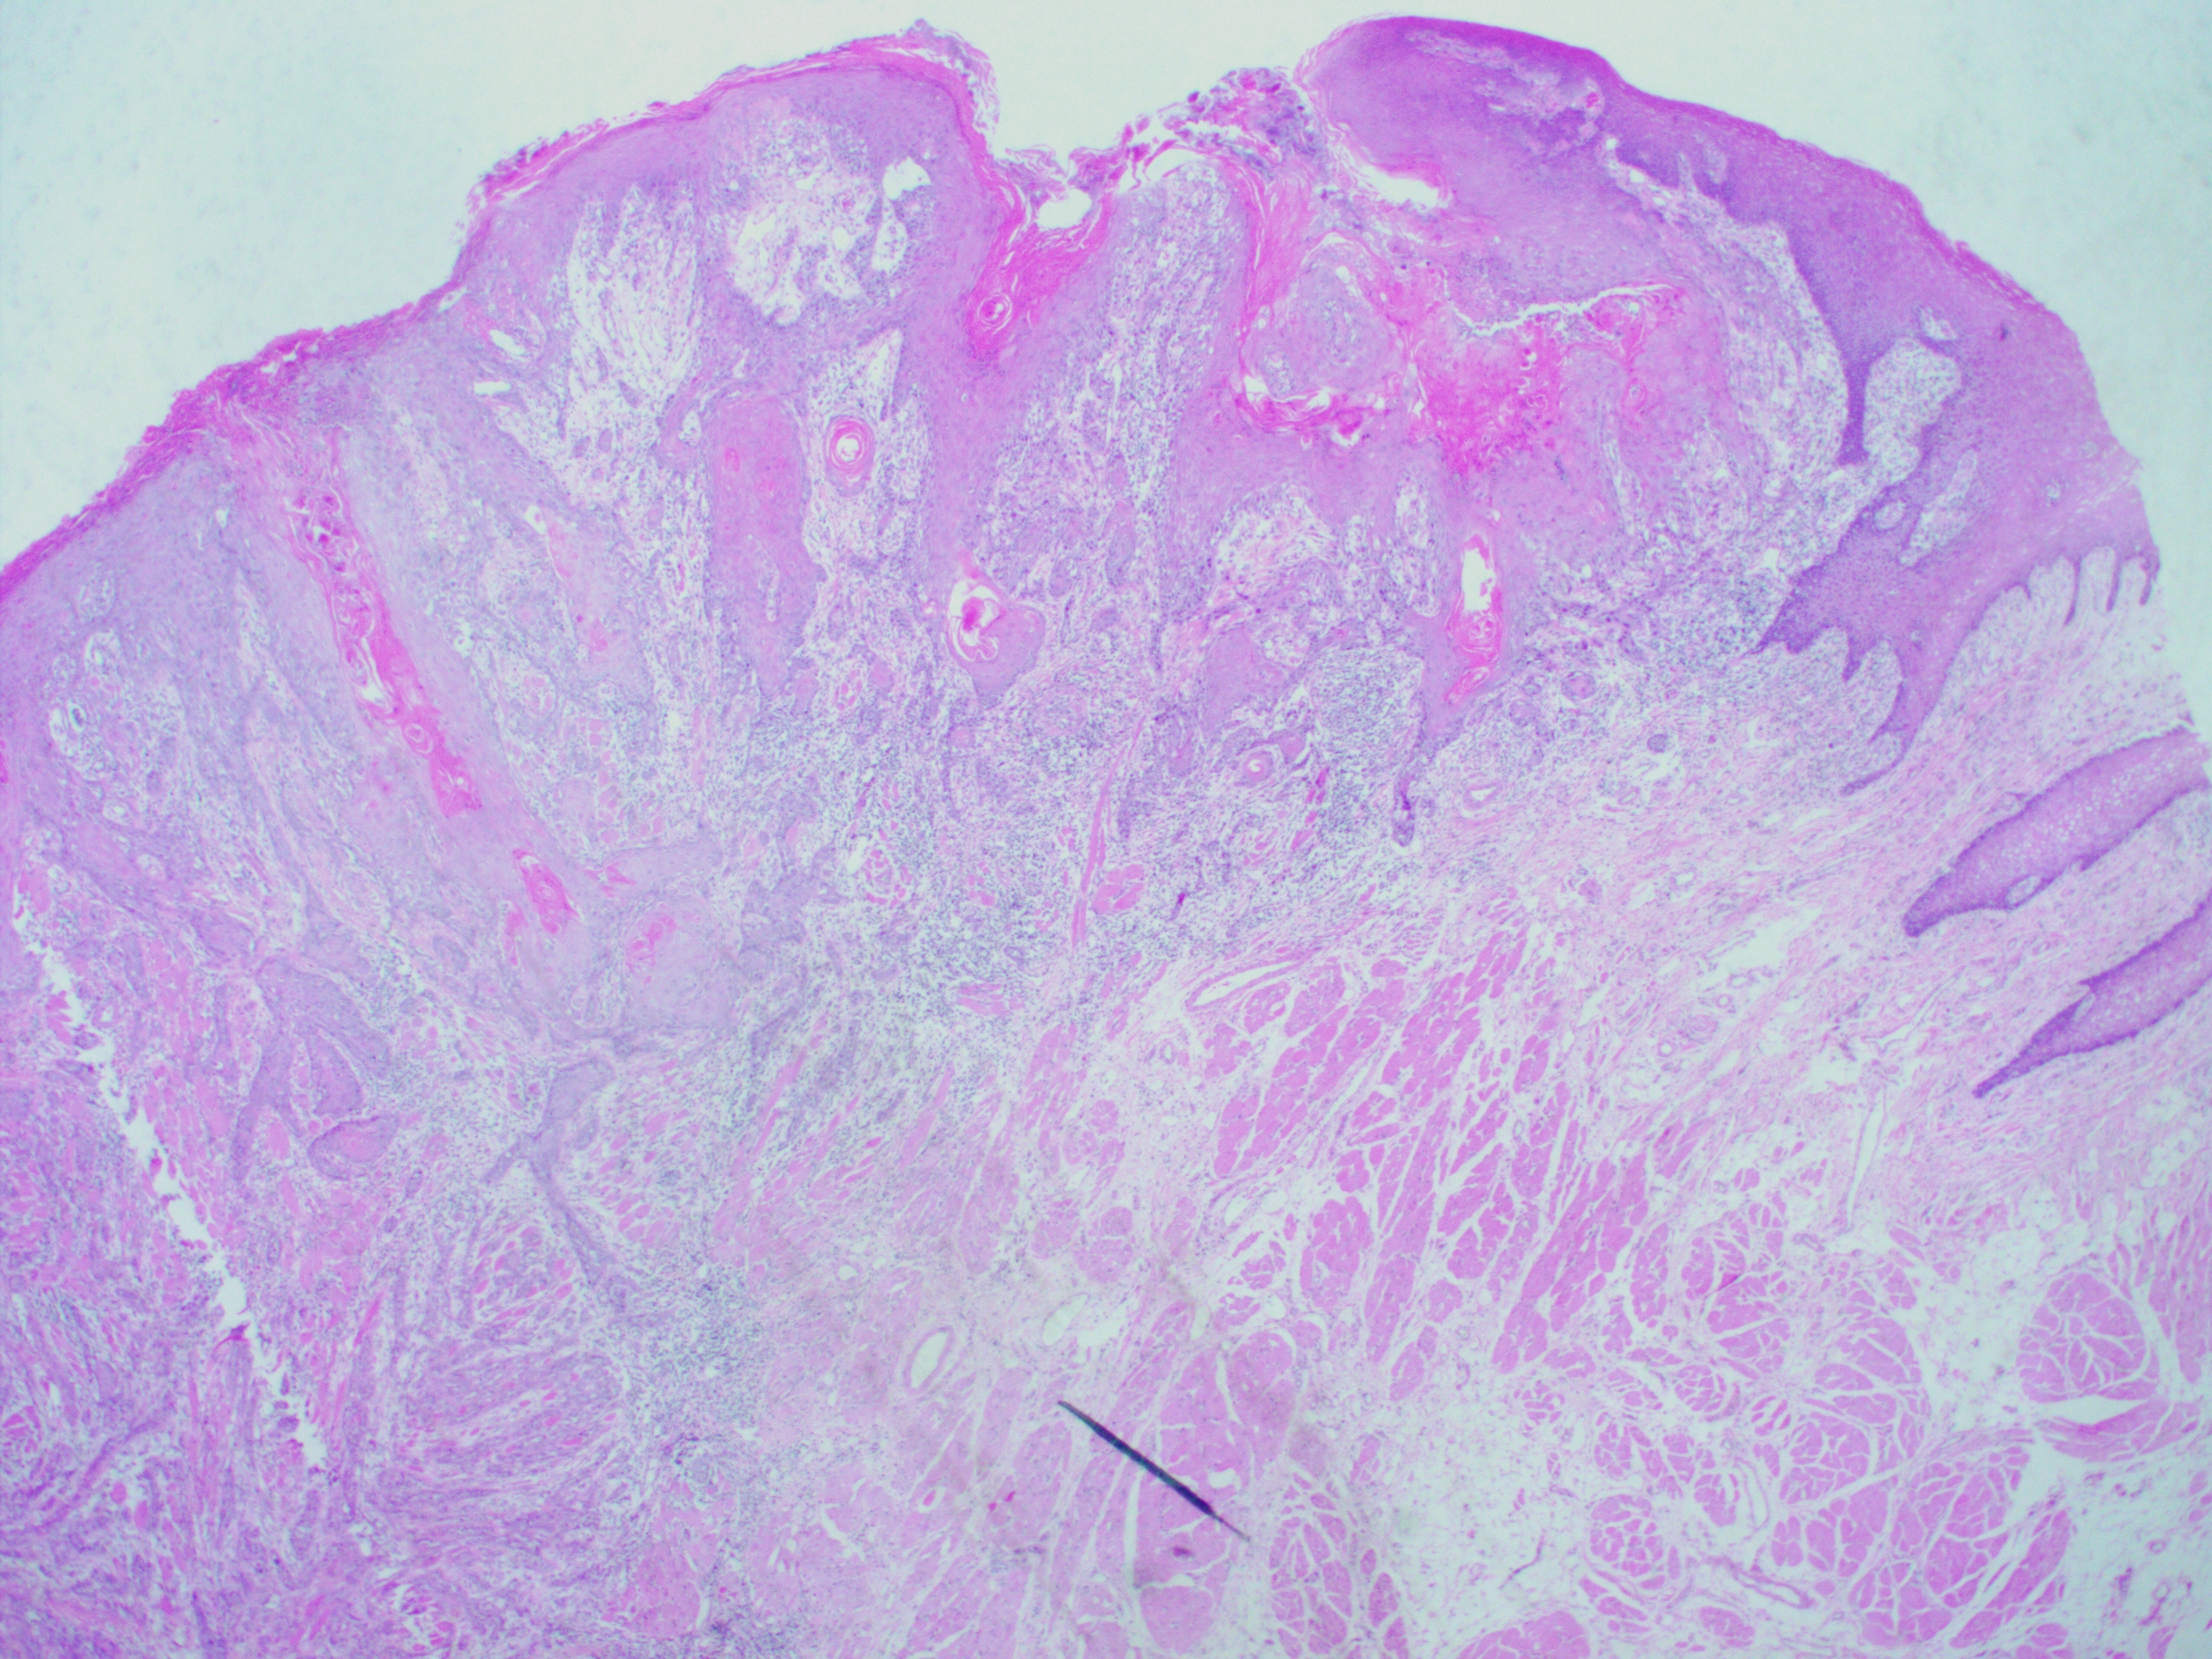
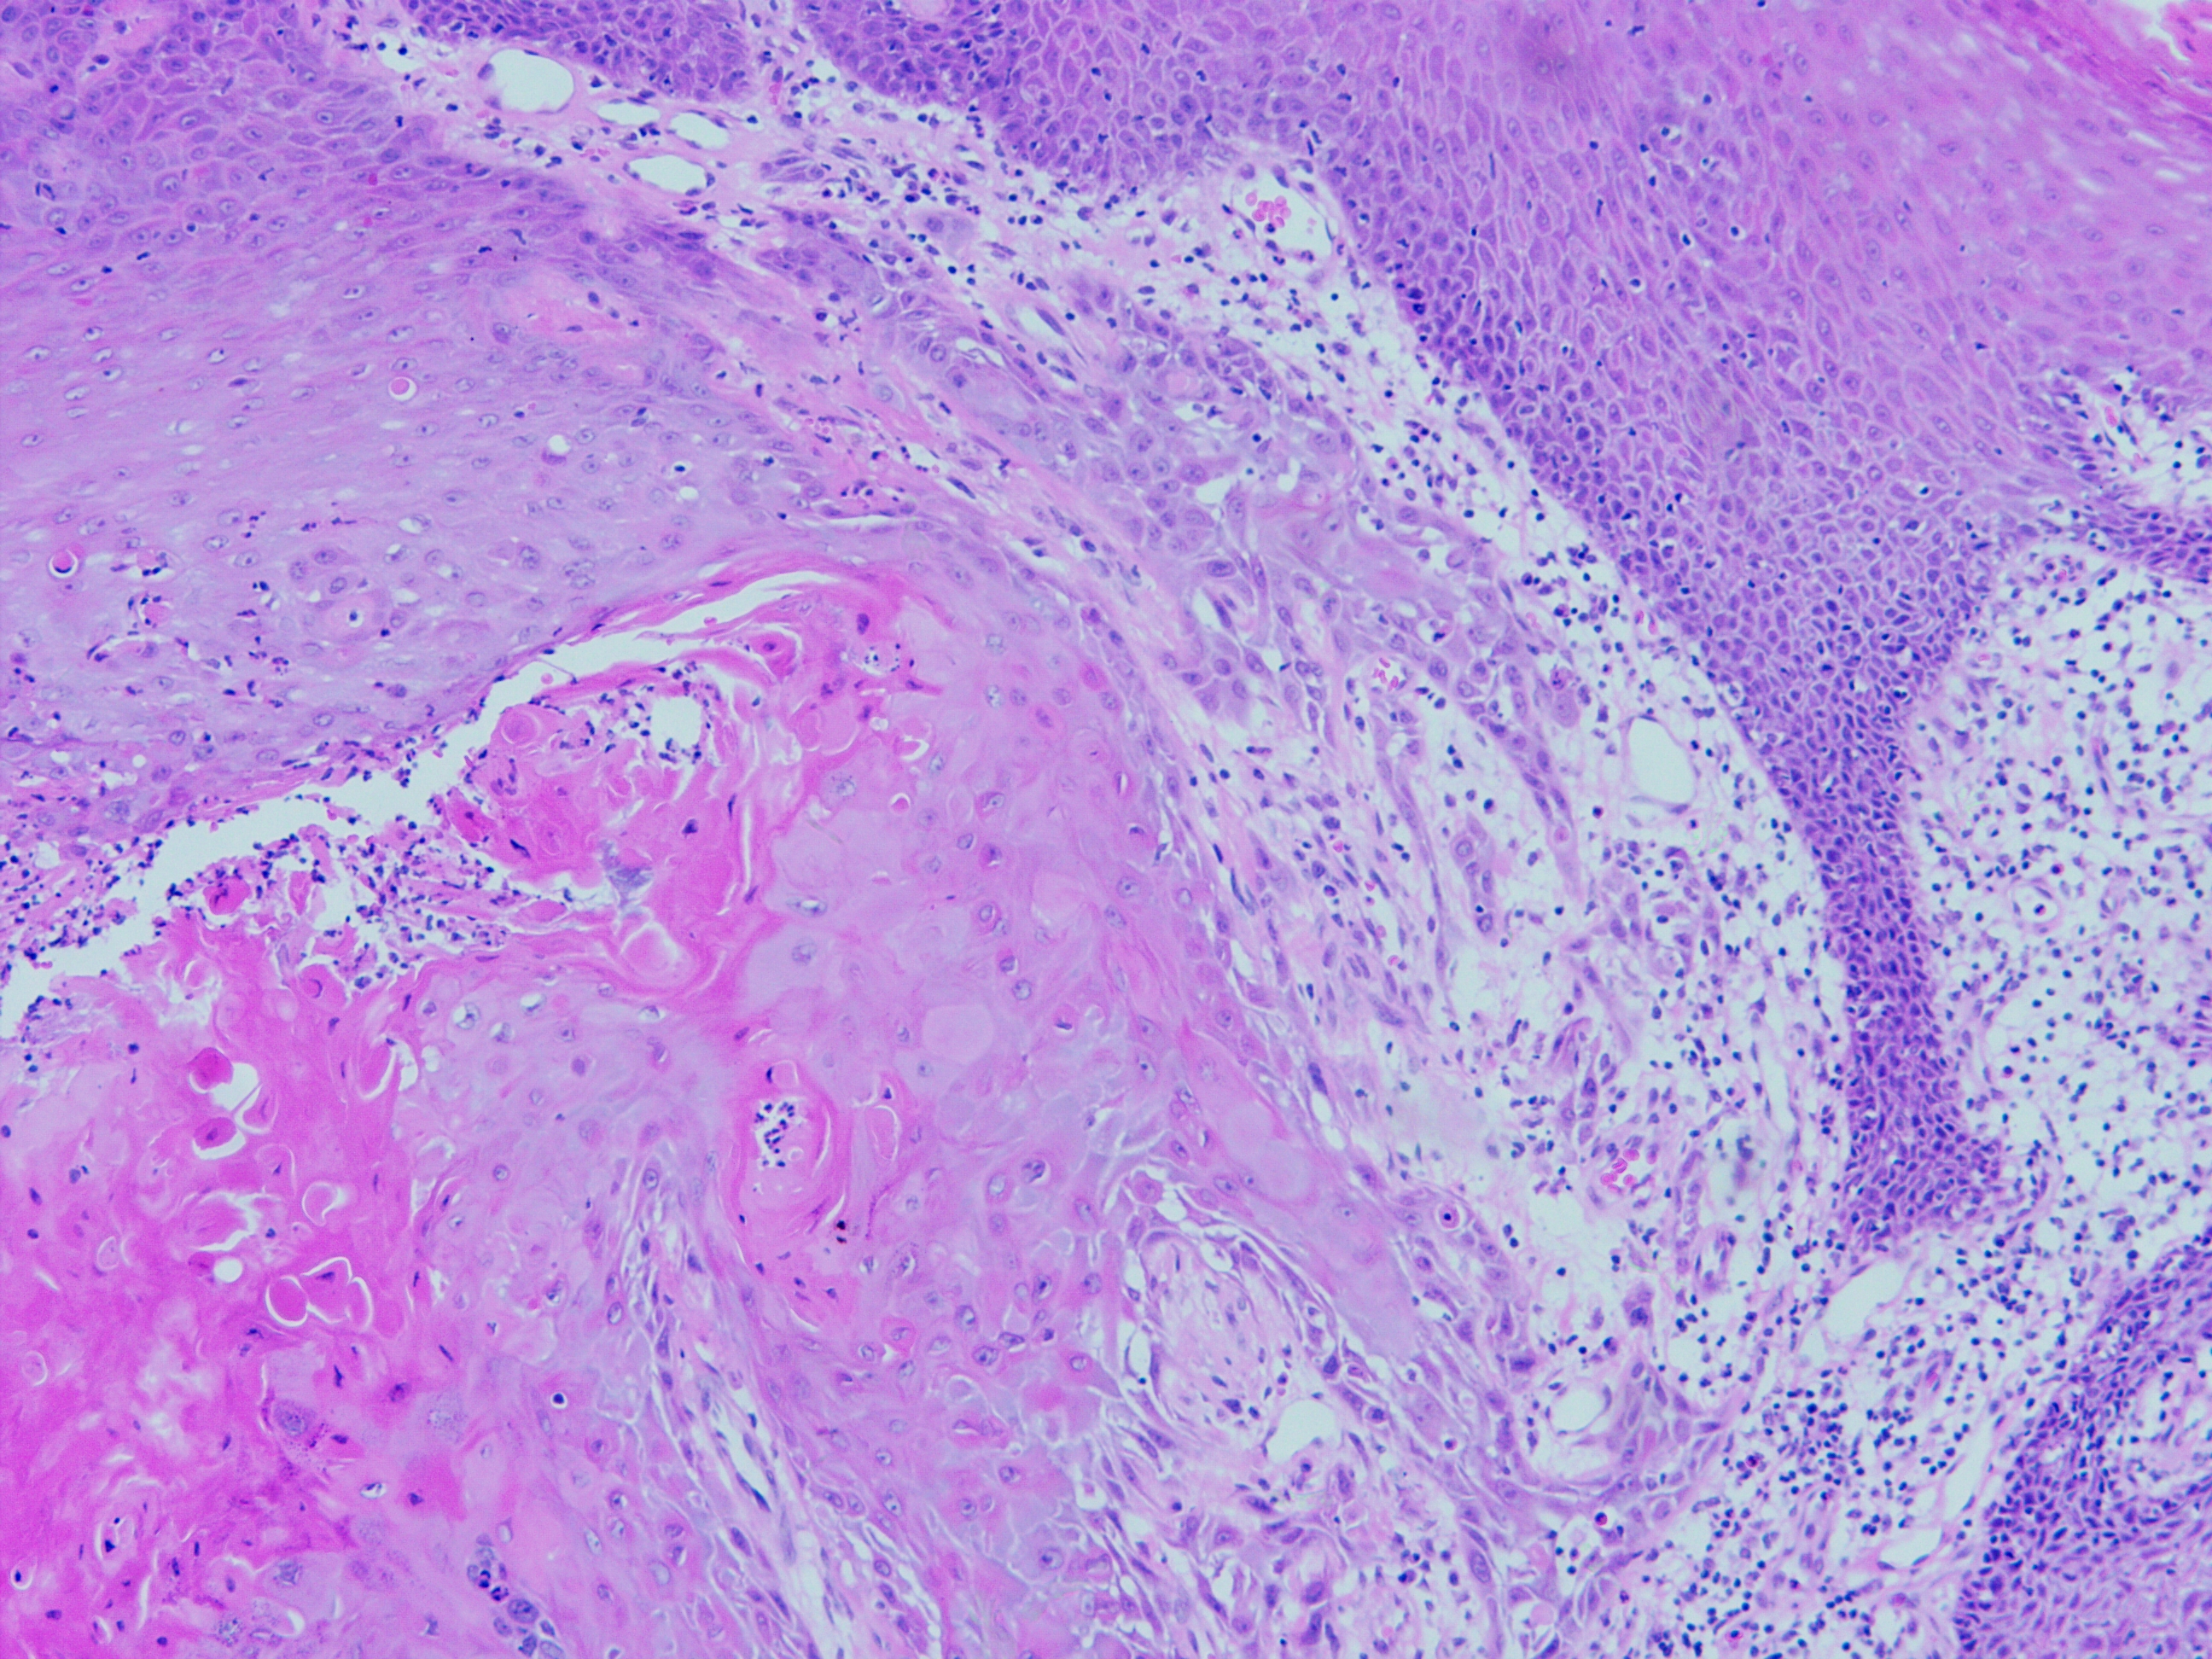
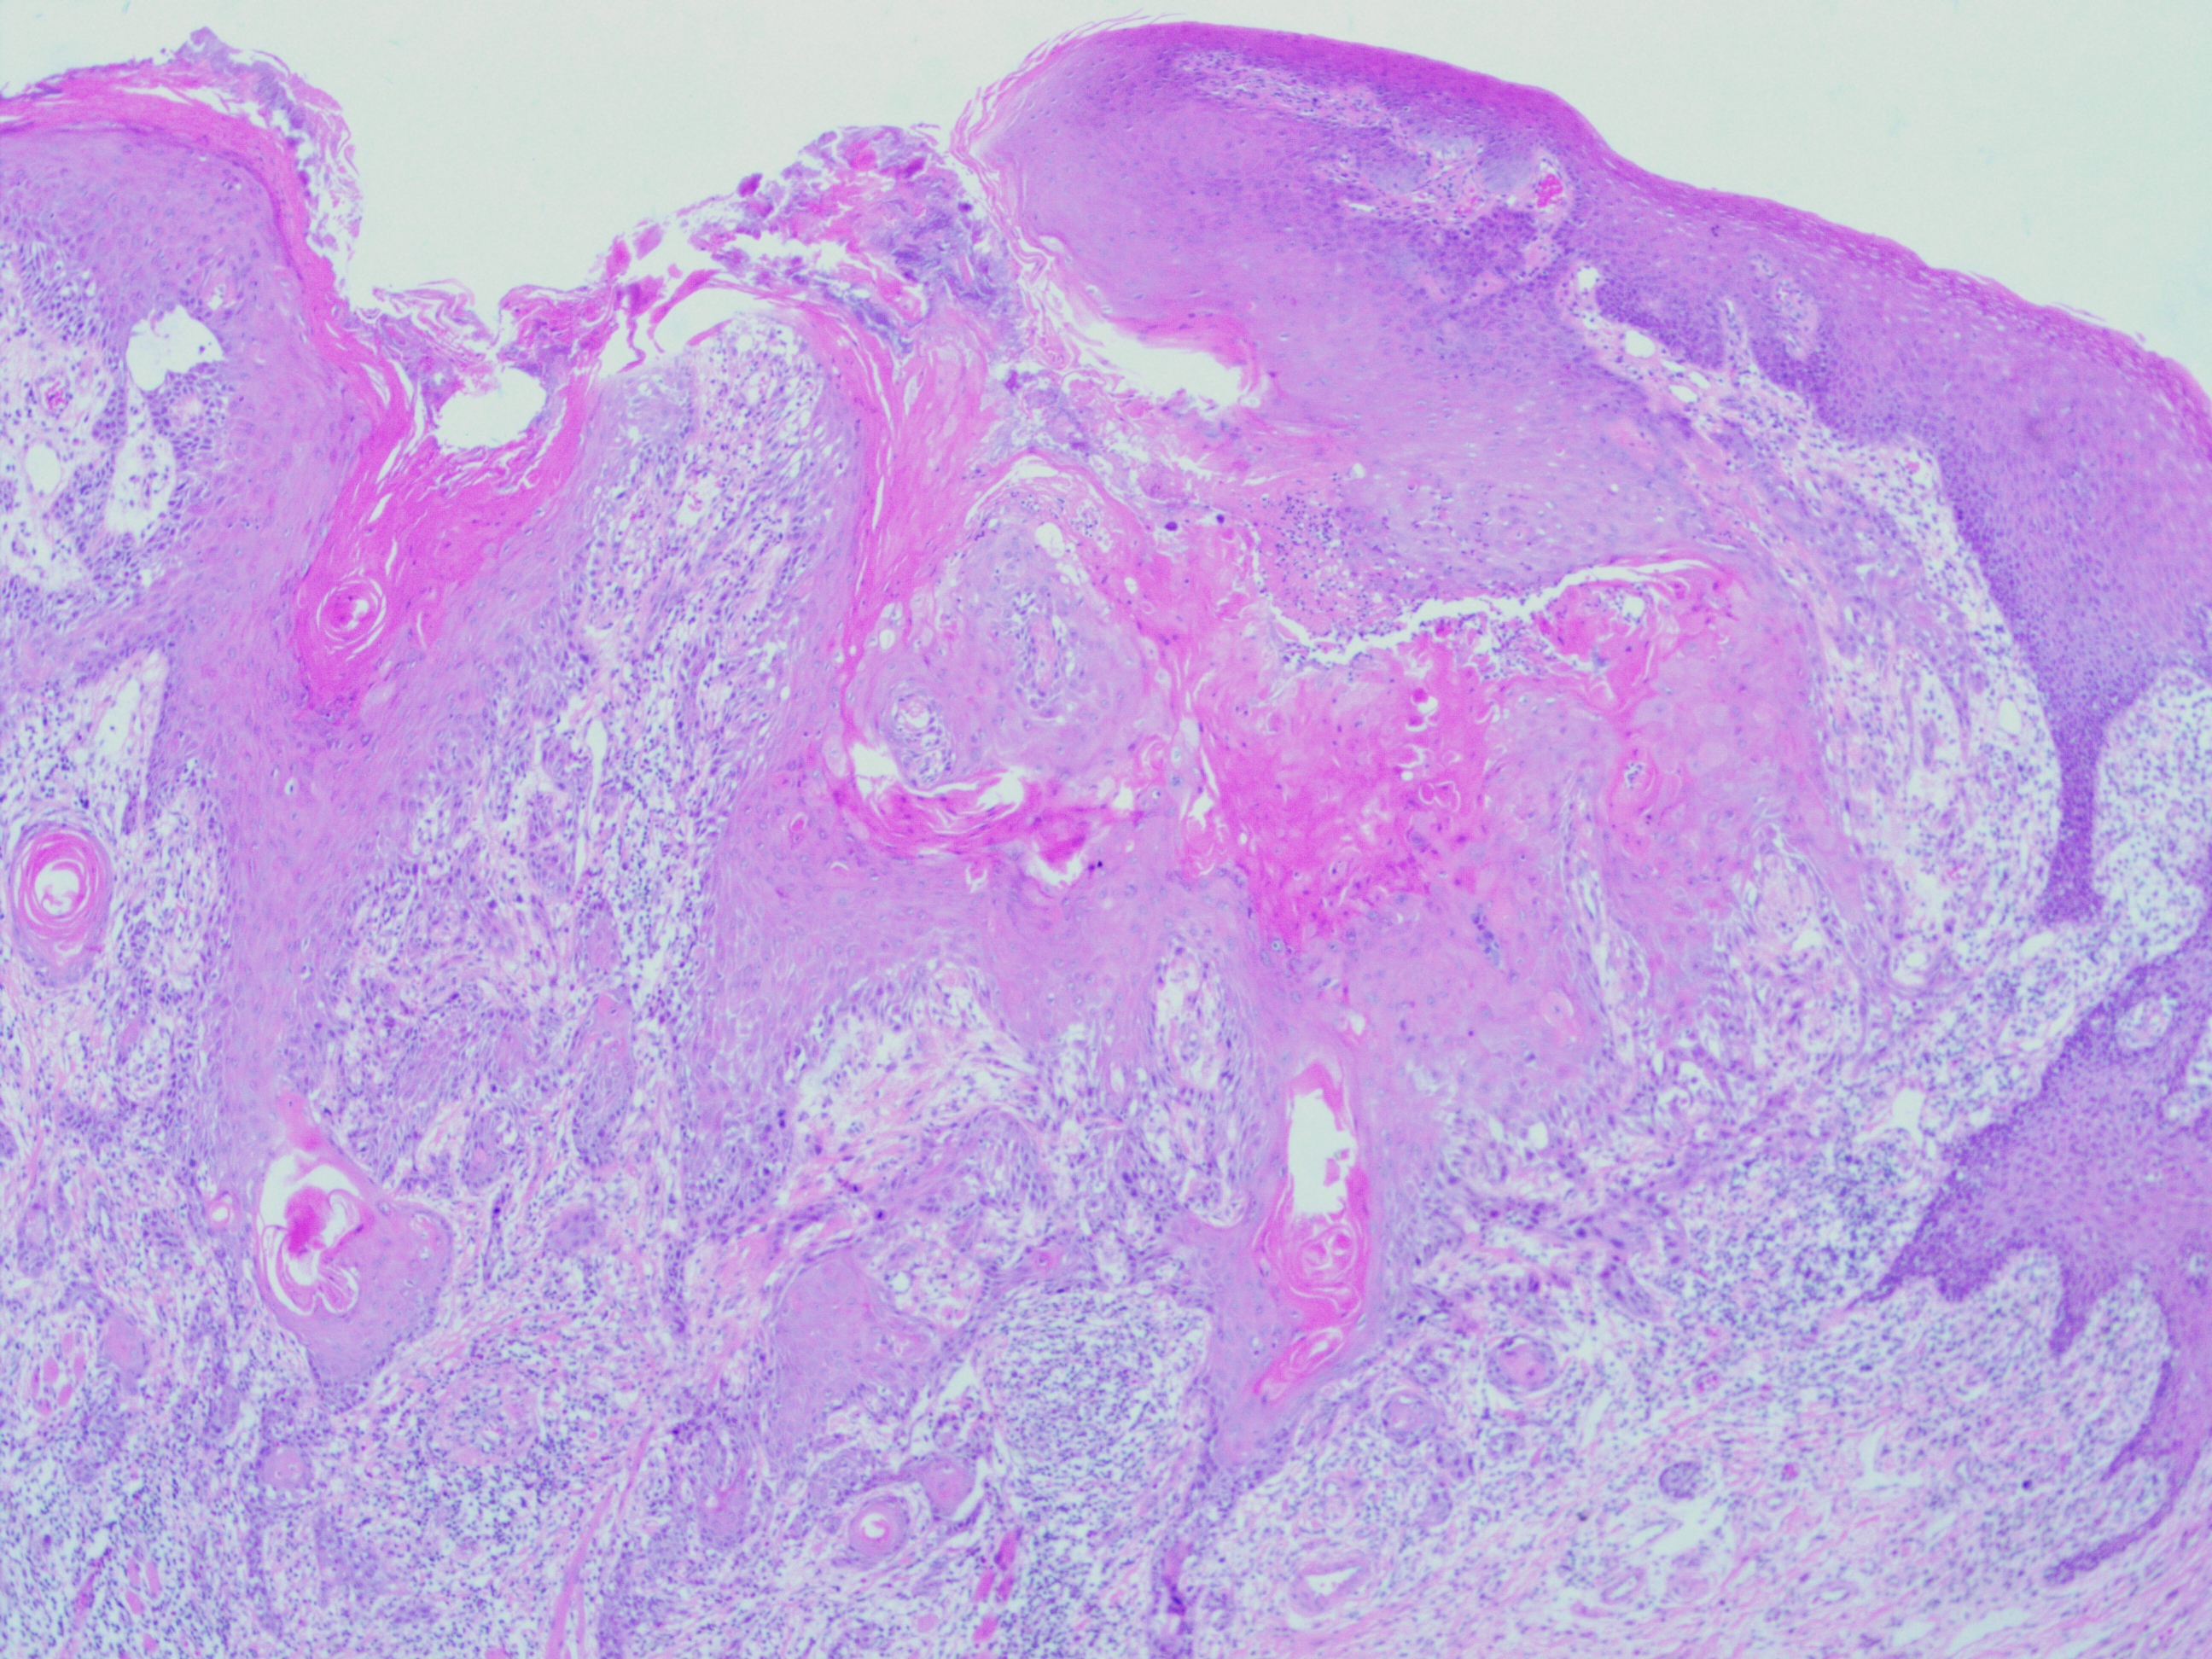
Histology of a lesion of the tongue (H&E). The pathologist photographed the lesion at total magnifications of 20×, 100× and 40×, in that order.
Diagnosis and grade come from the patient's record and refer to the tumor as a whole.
The recorded diagnosis is moderately differentiated squamous cell carcinoma of the tongue.